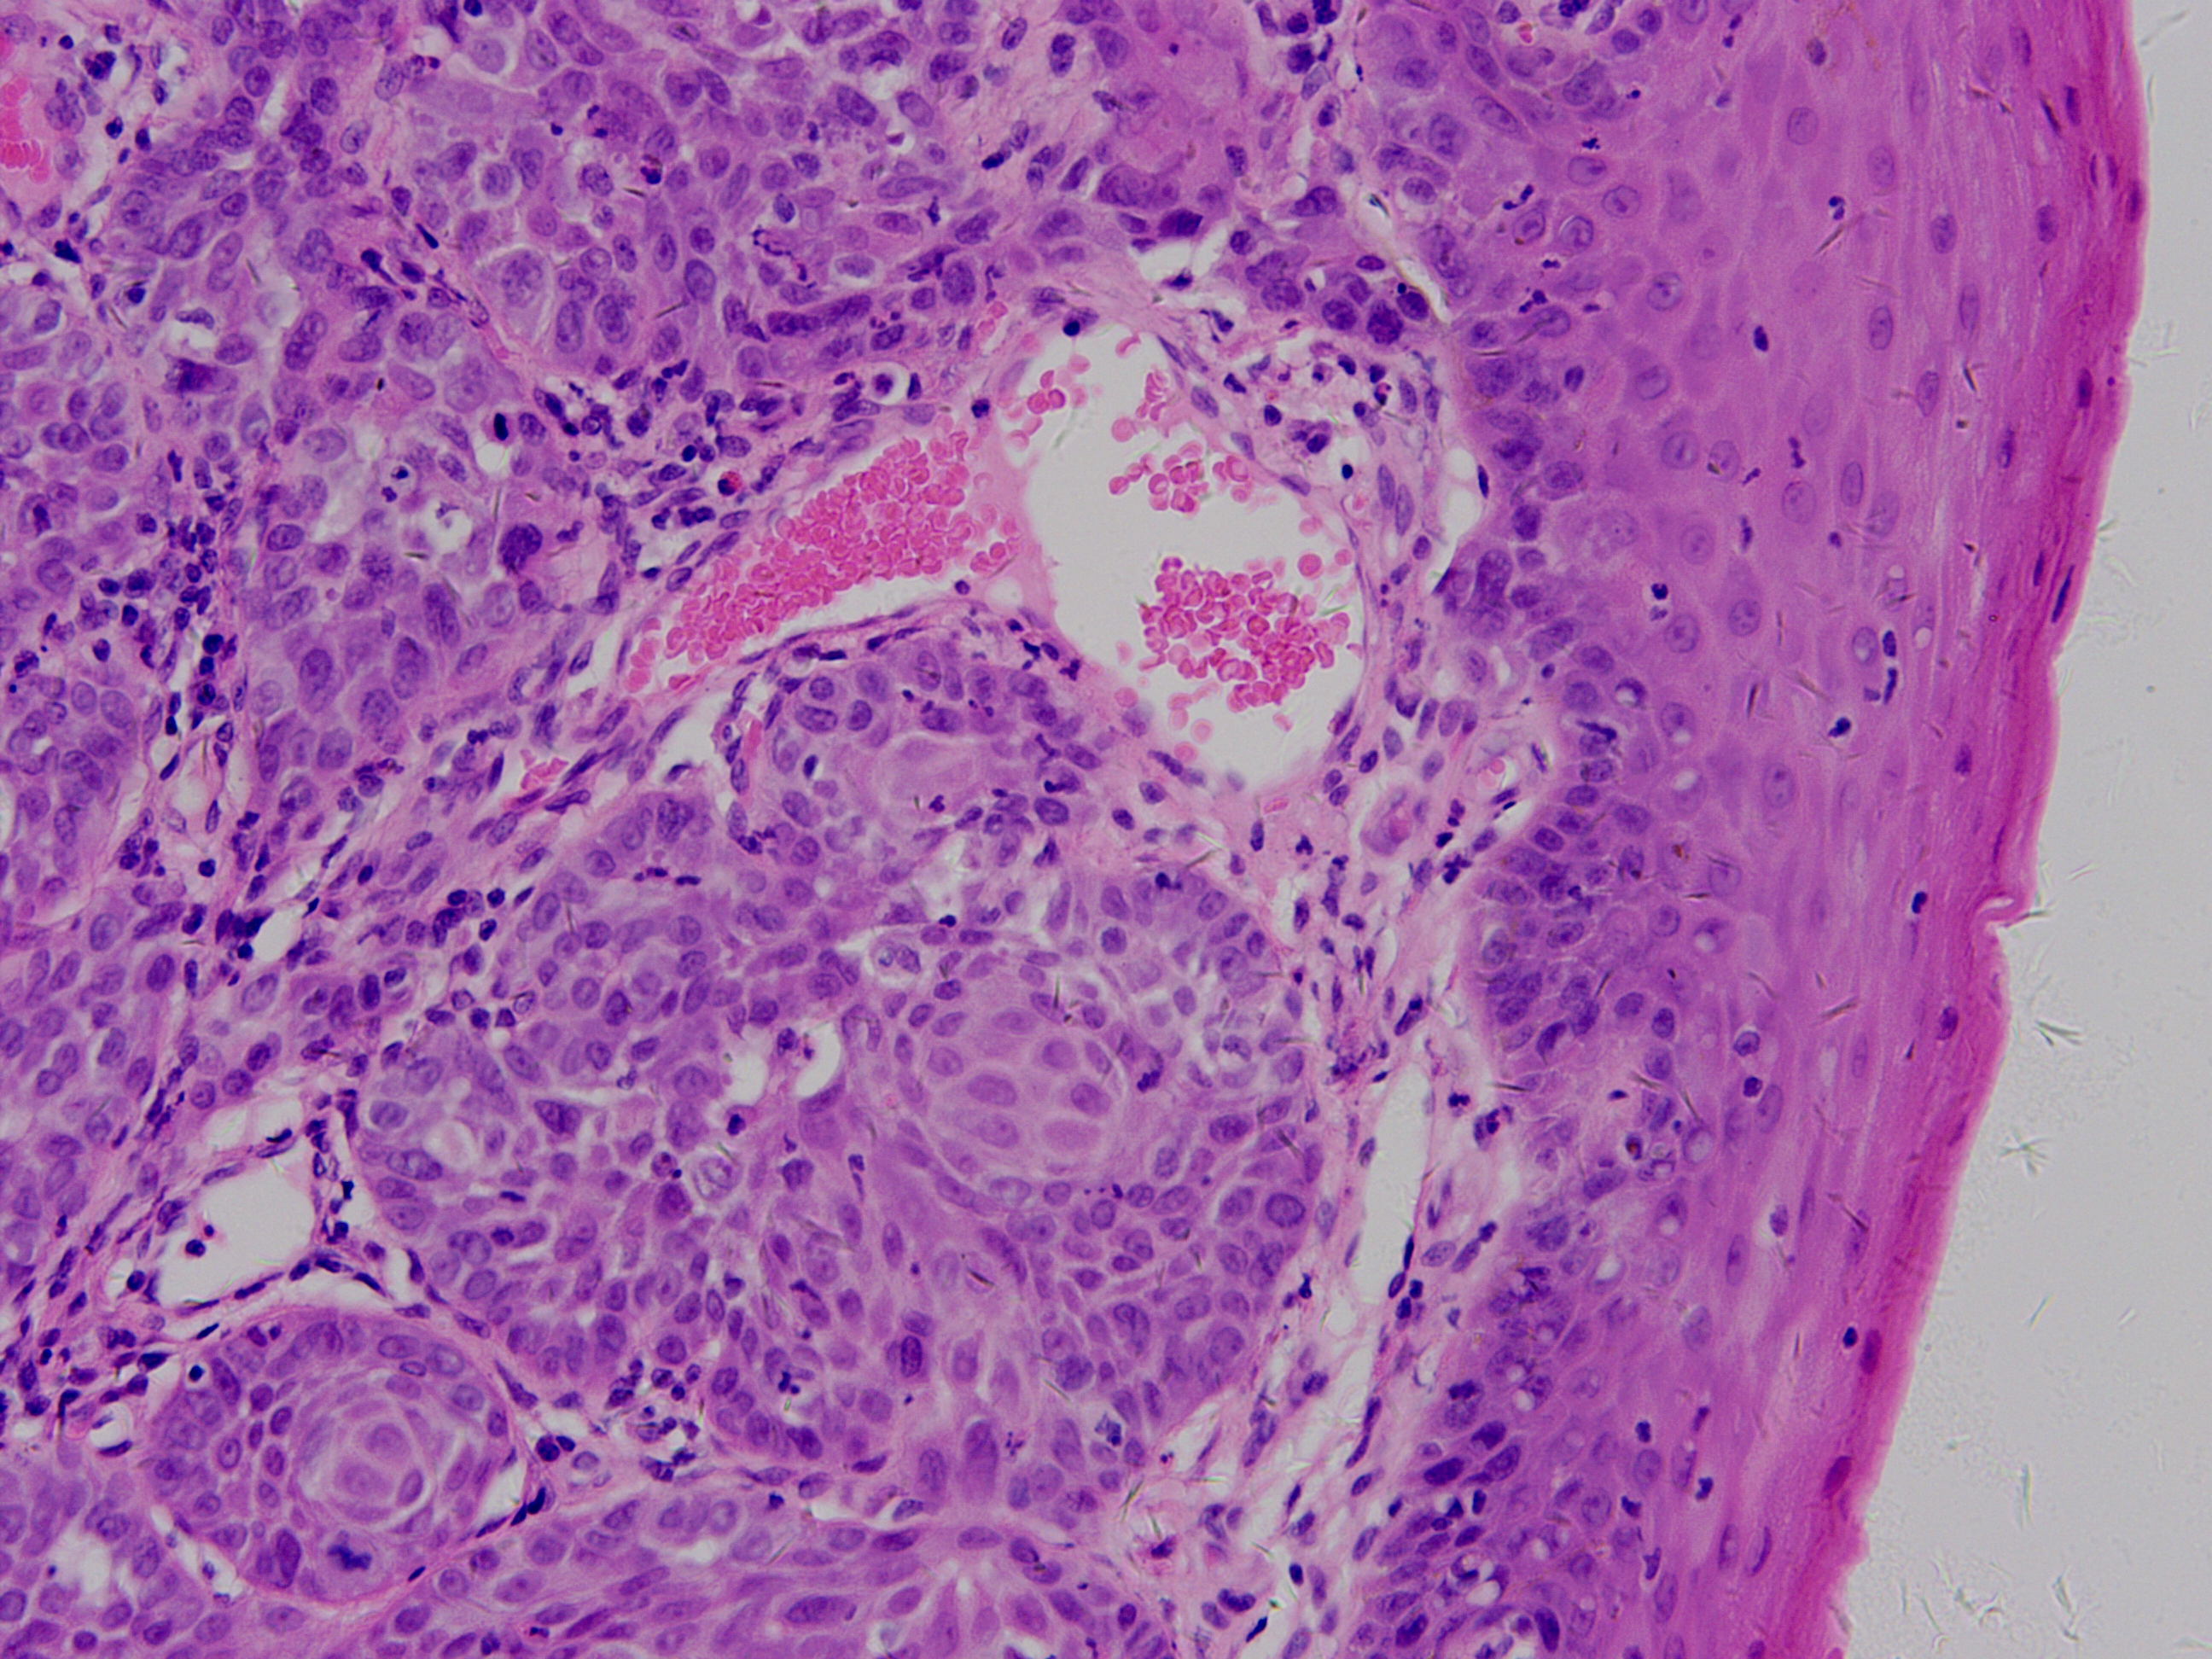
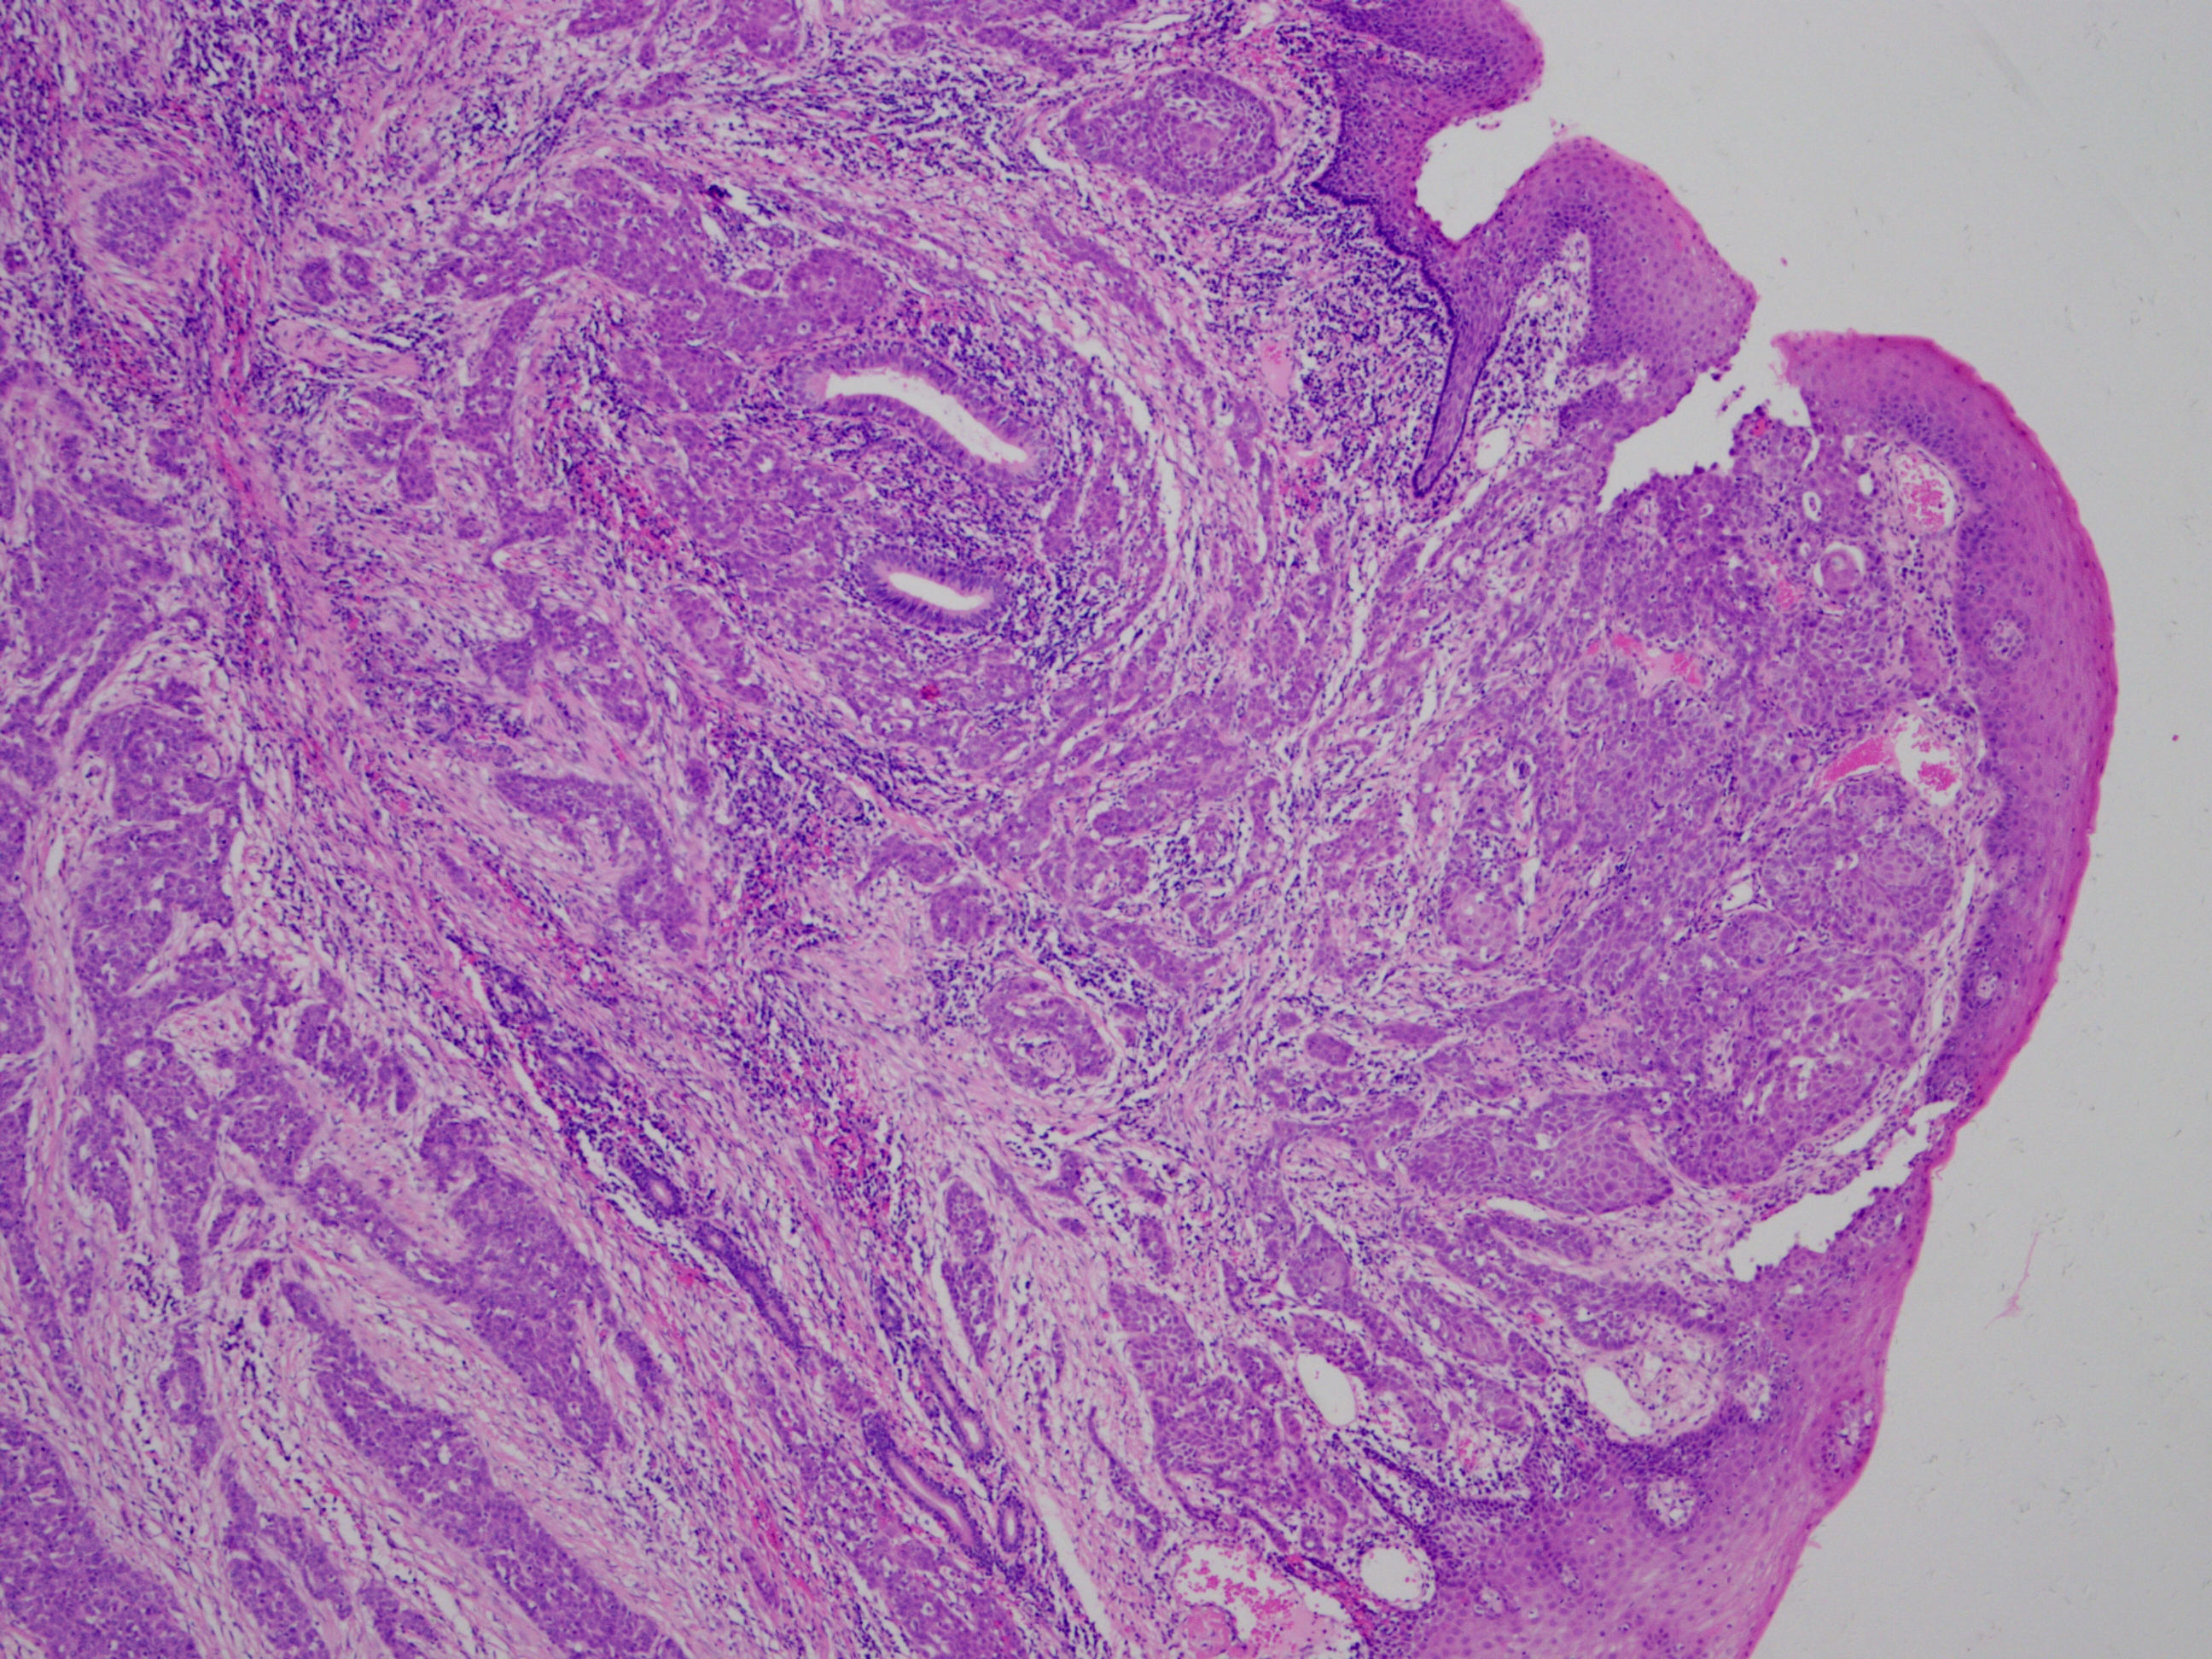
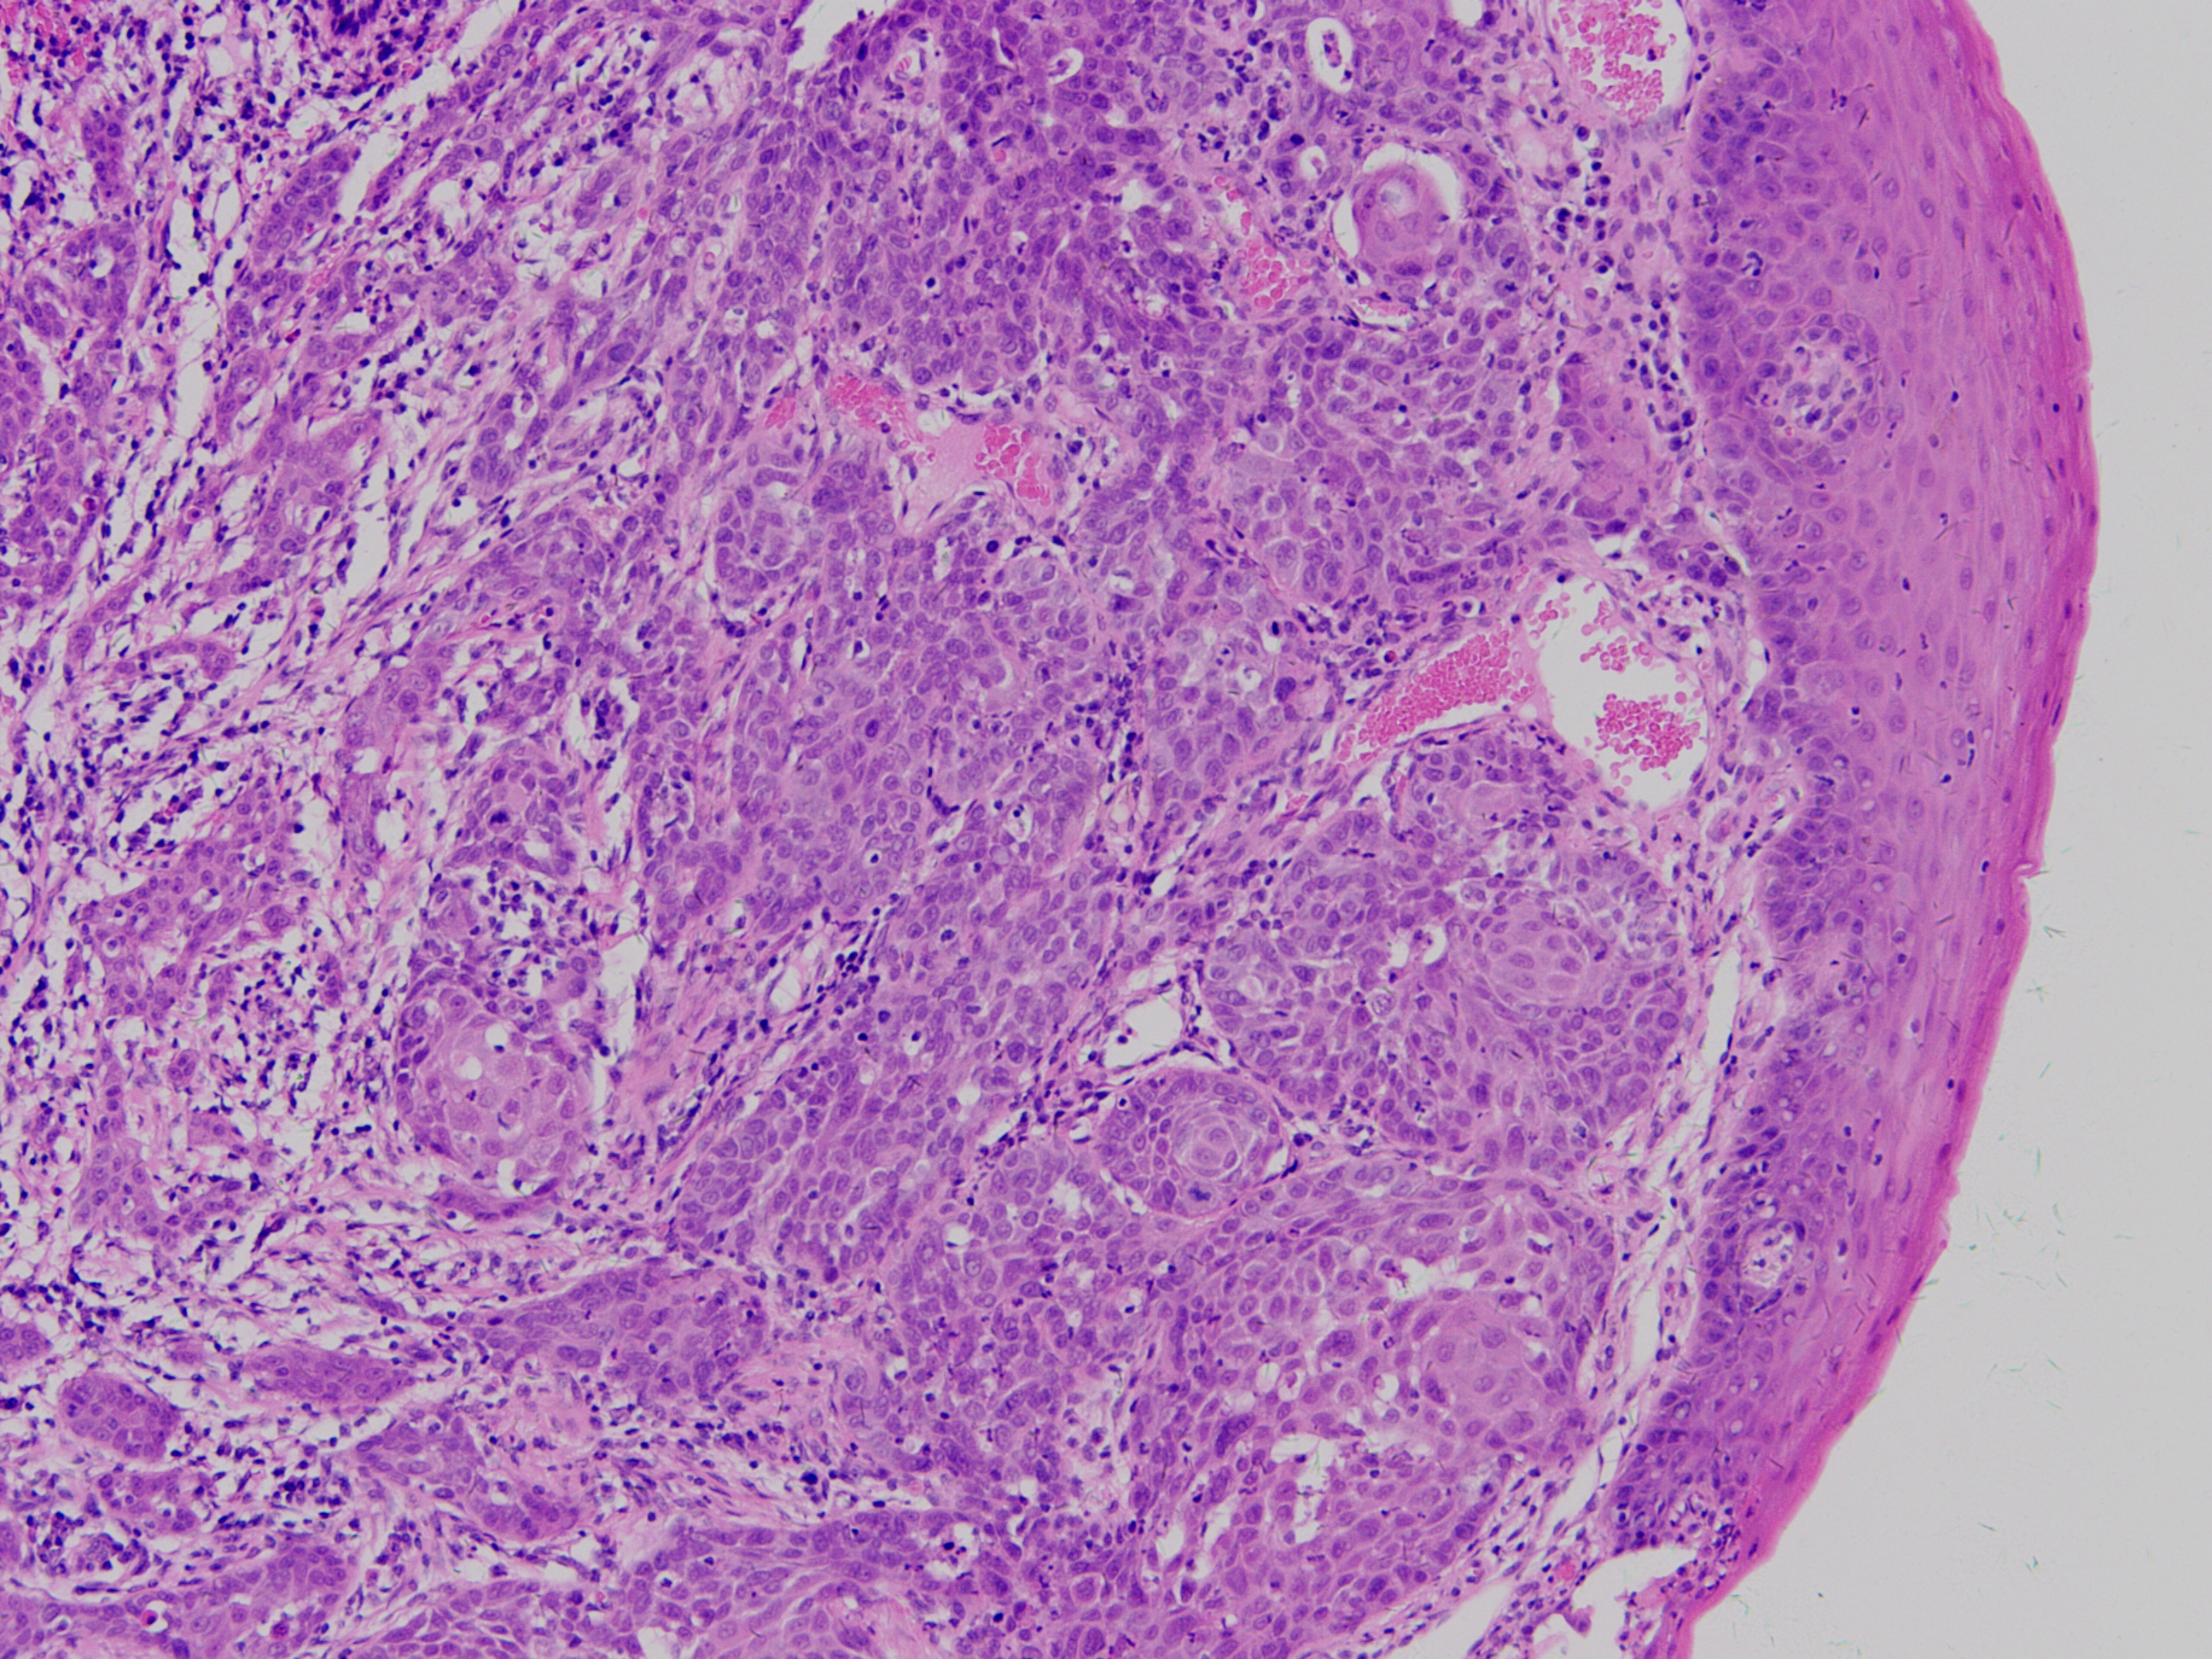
H&E-stained tissue from a patient who had surgery for a lesion of the buccal mucosa. The photos show the lesion using 20x, 4x and 10x objectives, in that order.
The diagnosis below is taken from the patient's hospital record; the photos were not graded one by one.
Diagnosis: squamous cell carcinoma
Histologic grade: moderately differentiated